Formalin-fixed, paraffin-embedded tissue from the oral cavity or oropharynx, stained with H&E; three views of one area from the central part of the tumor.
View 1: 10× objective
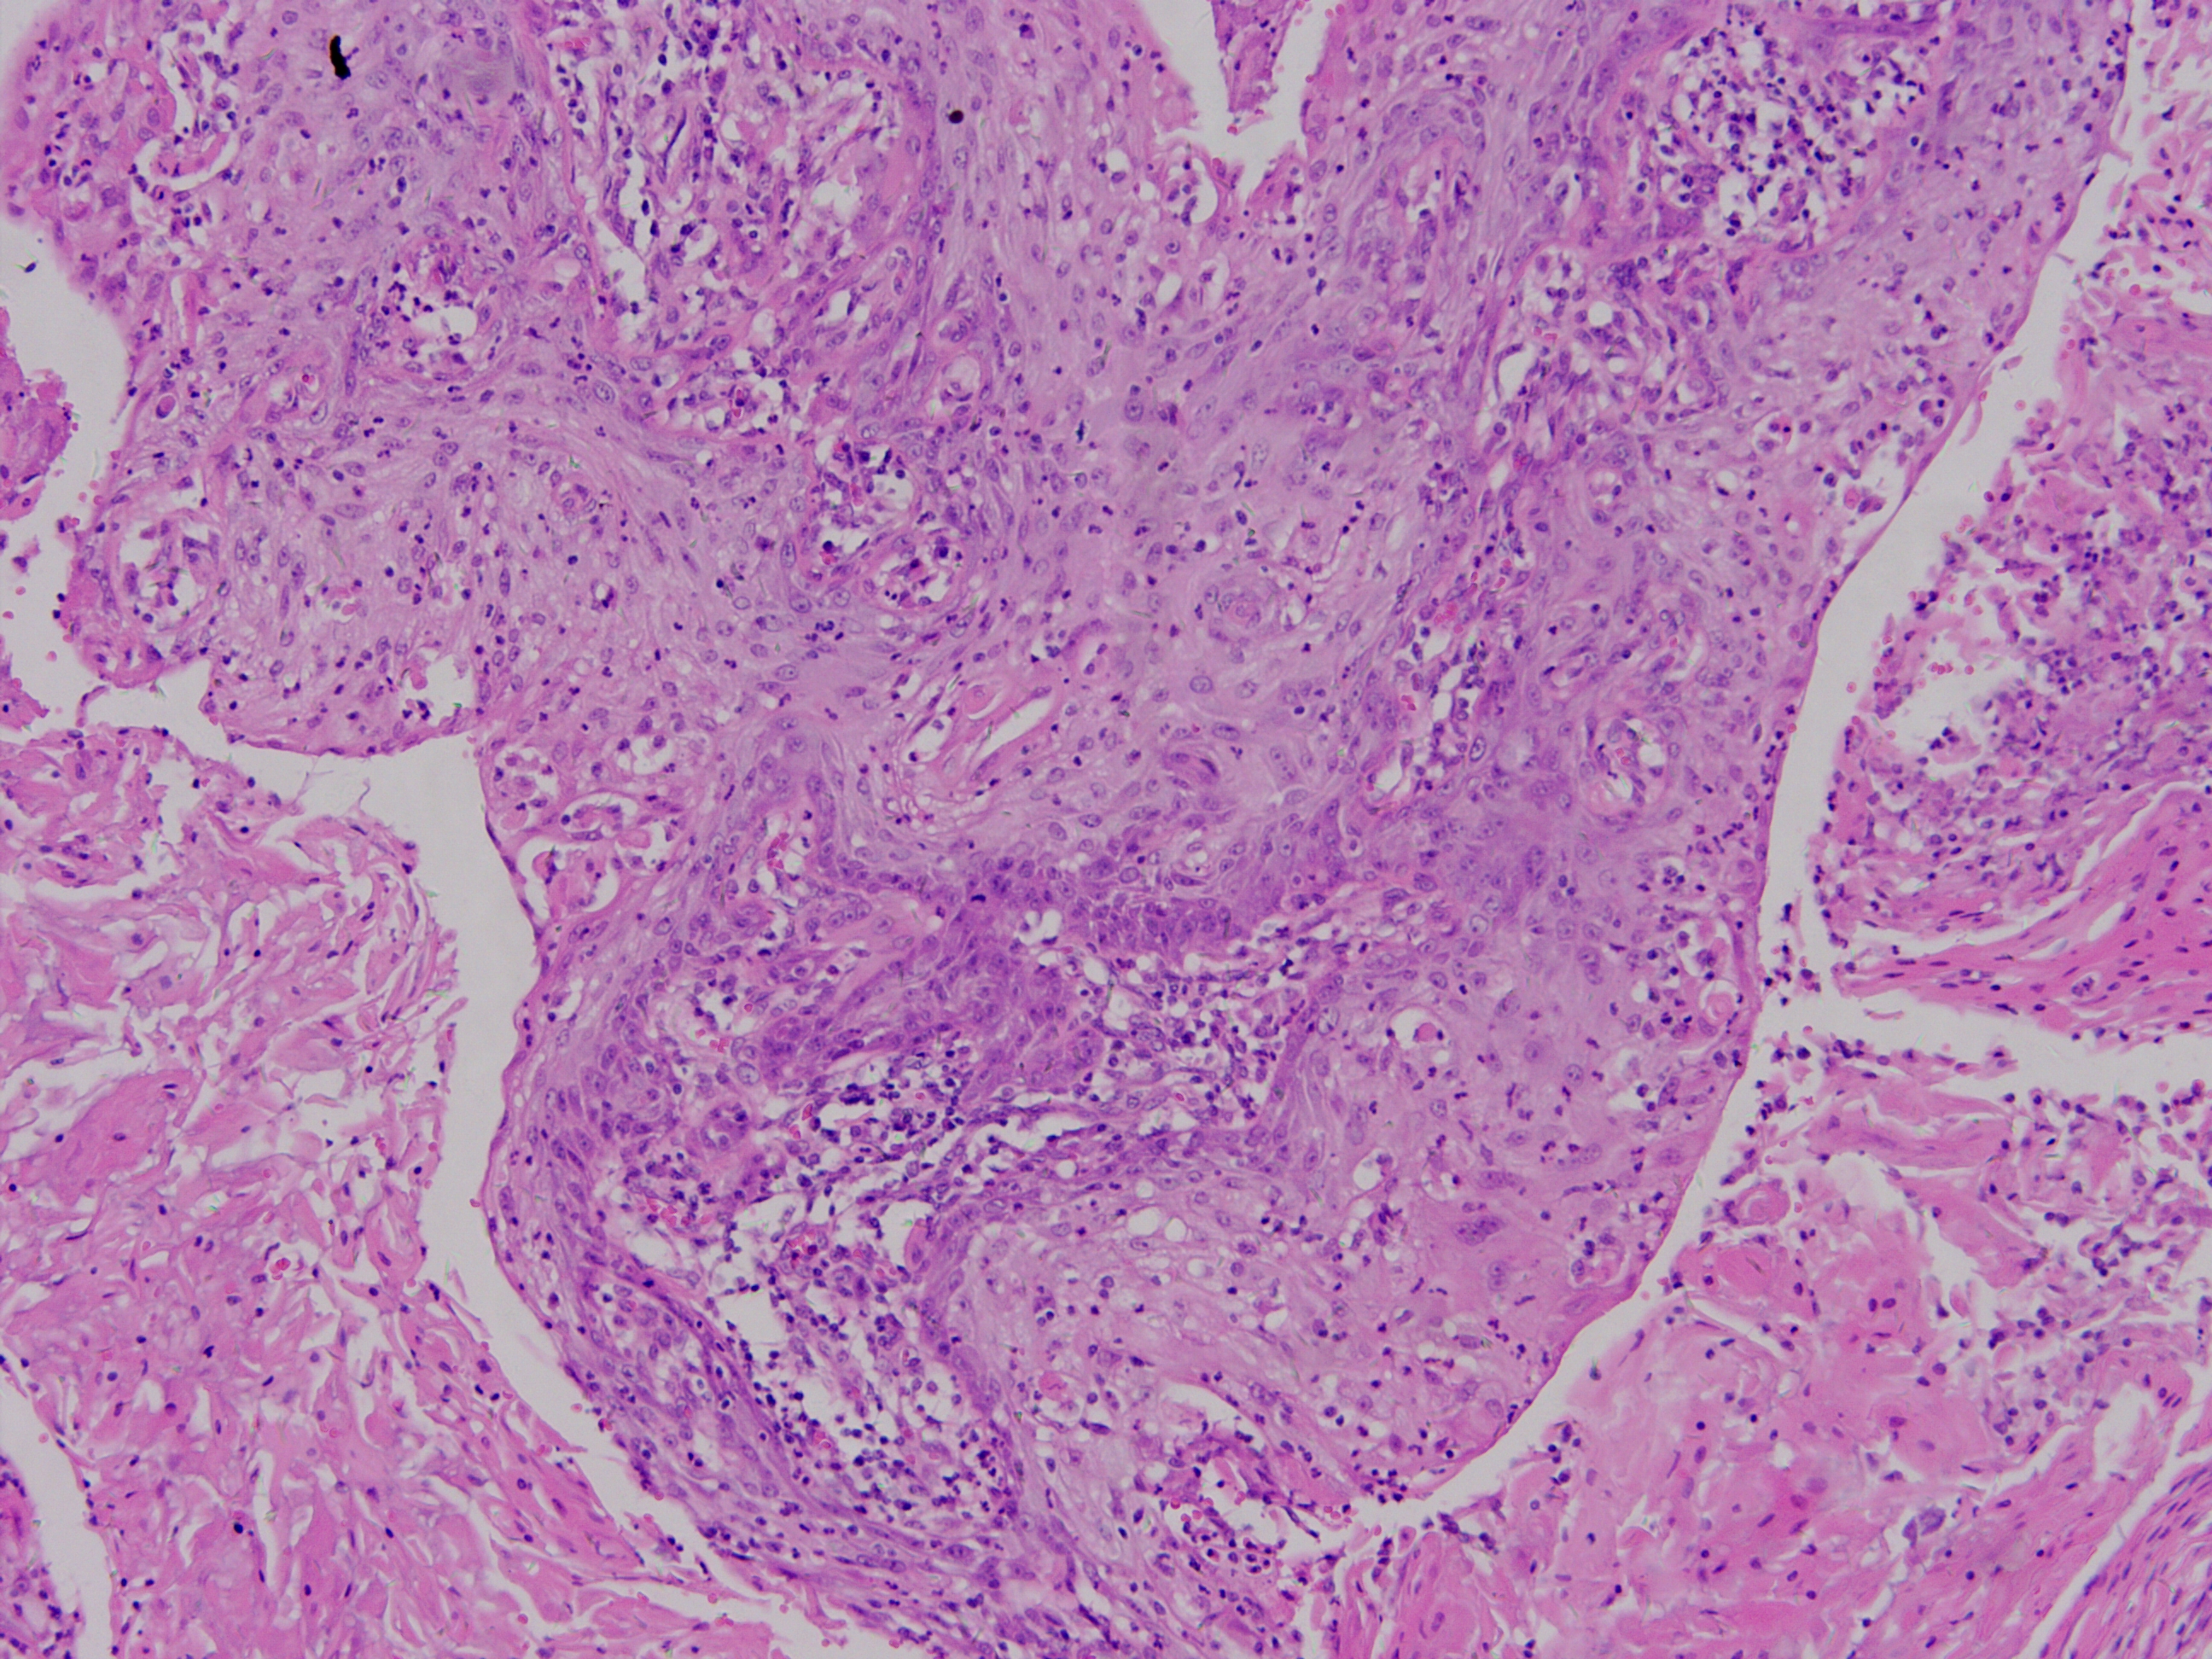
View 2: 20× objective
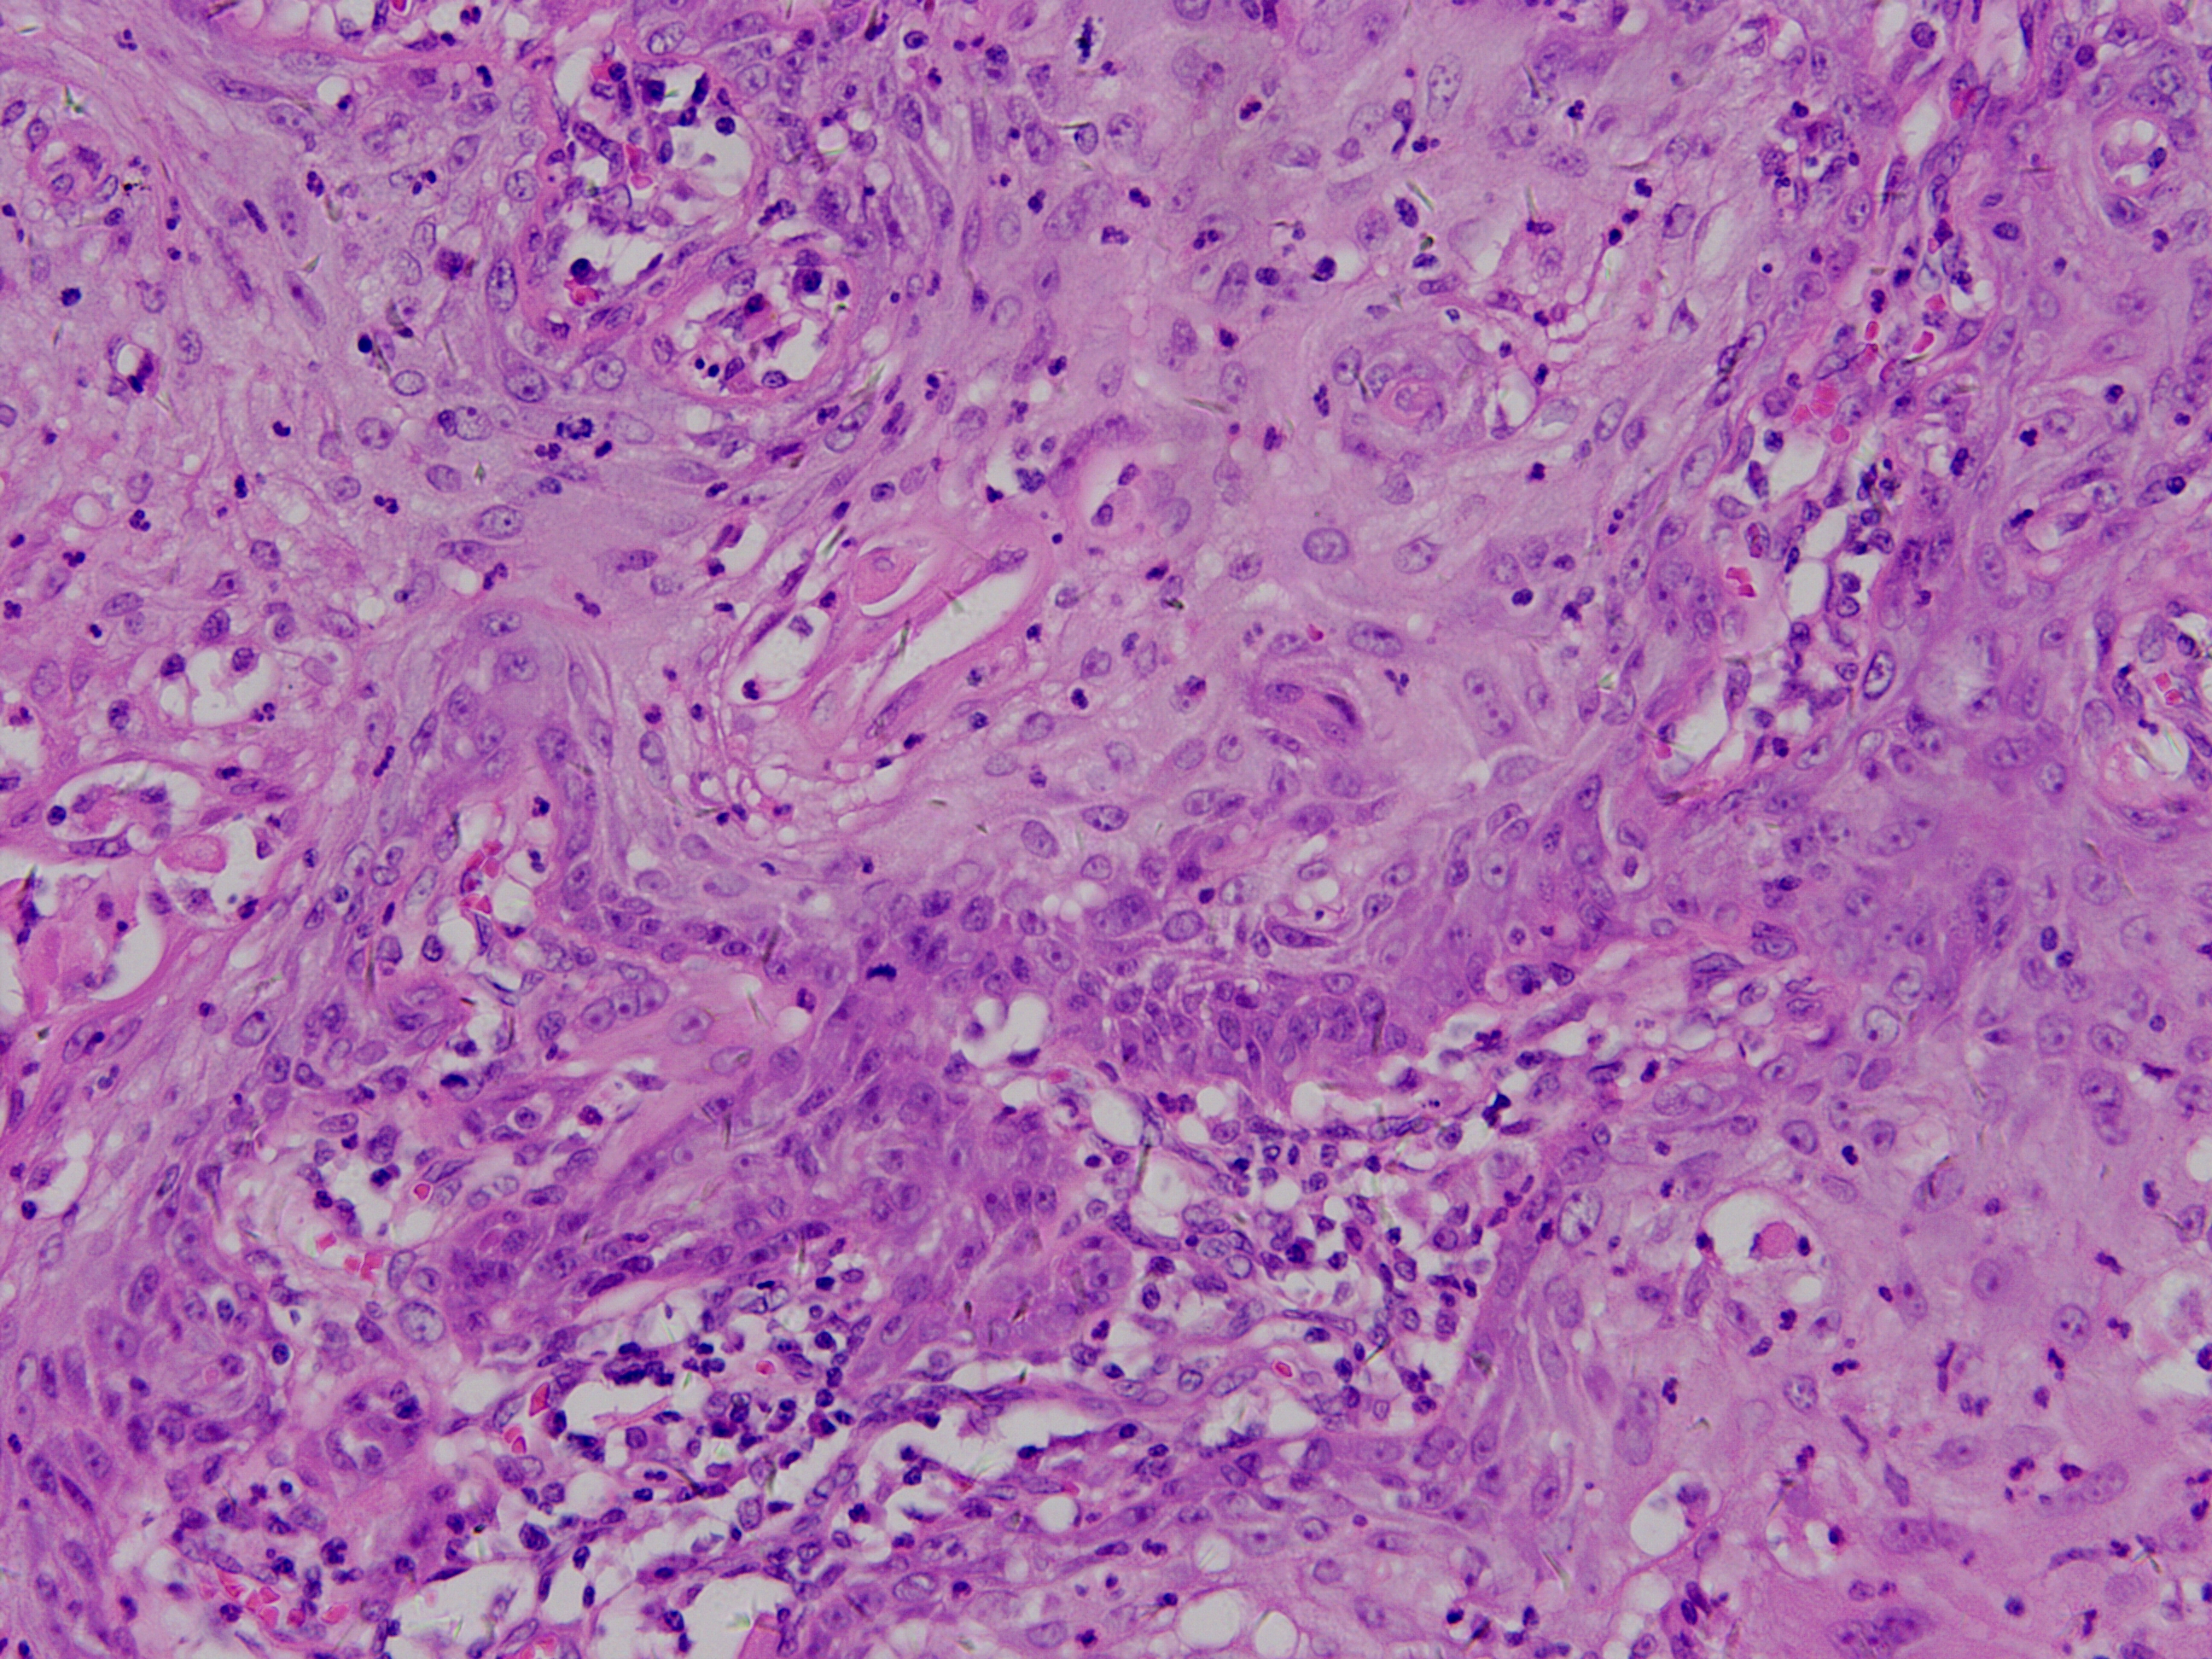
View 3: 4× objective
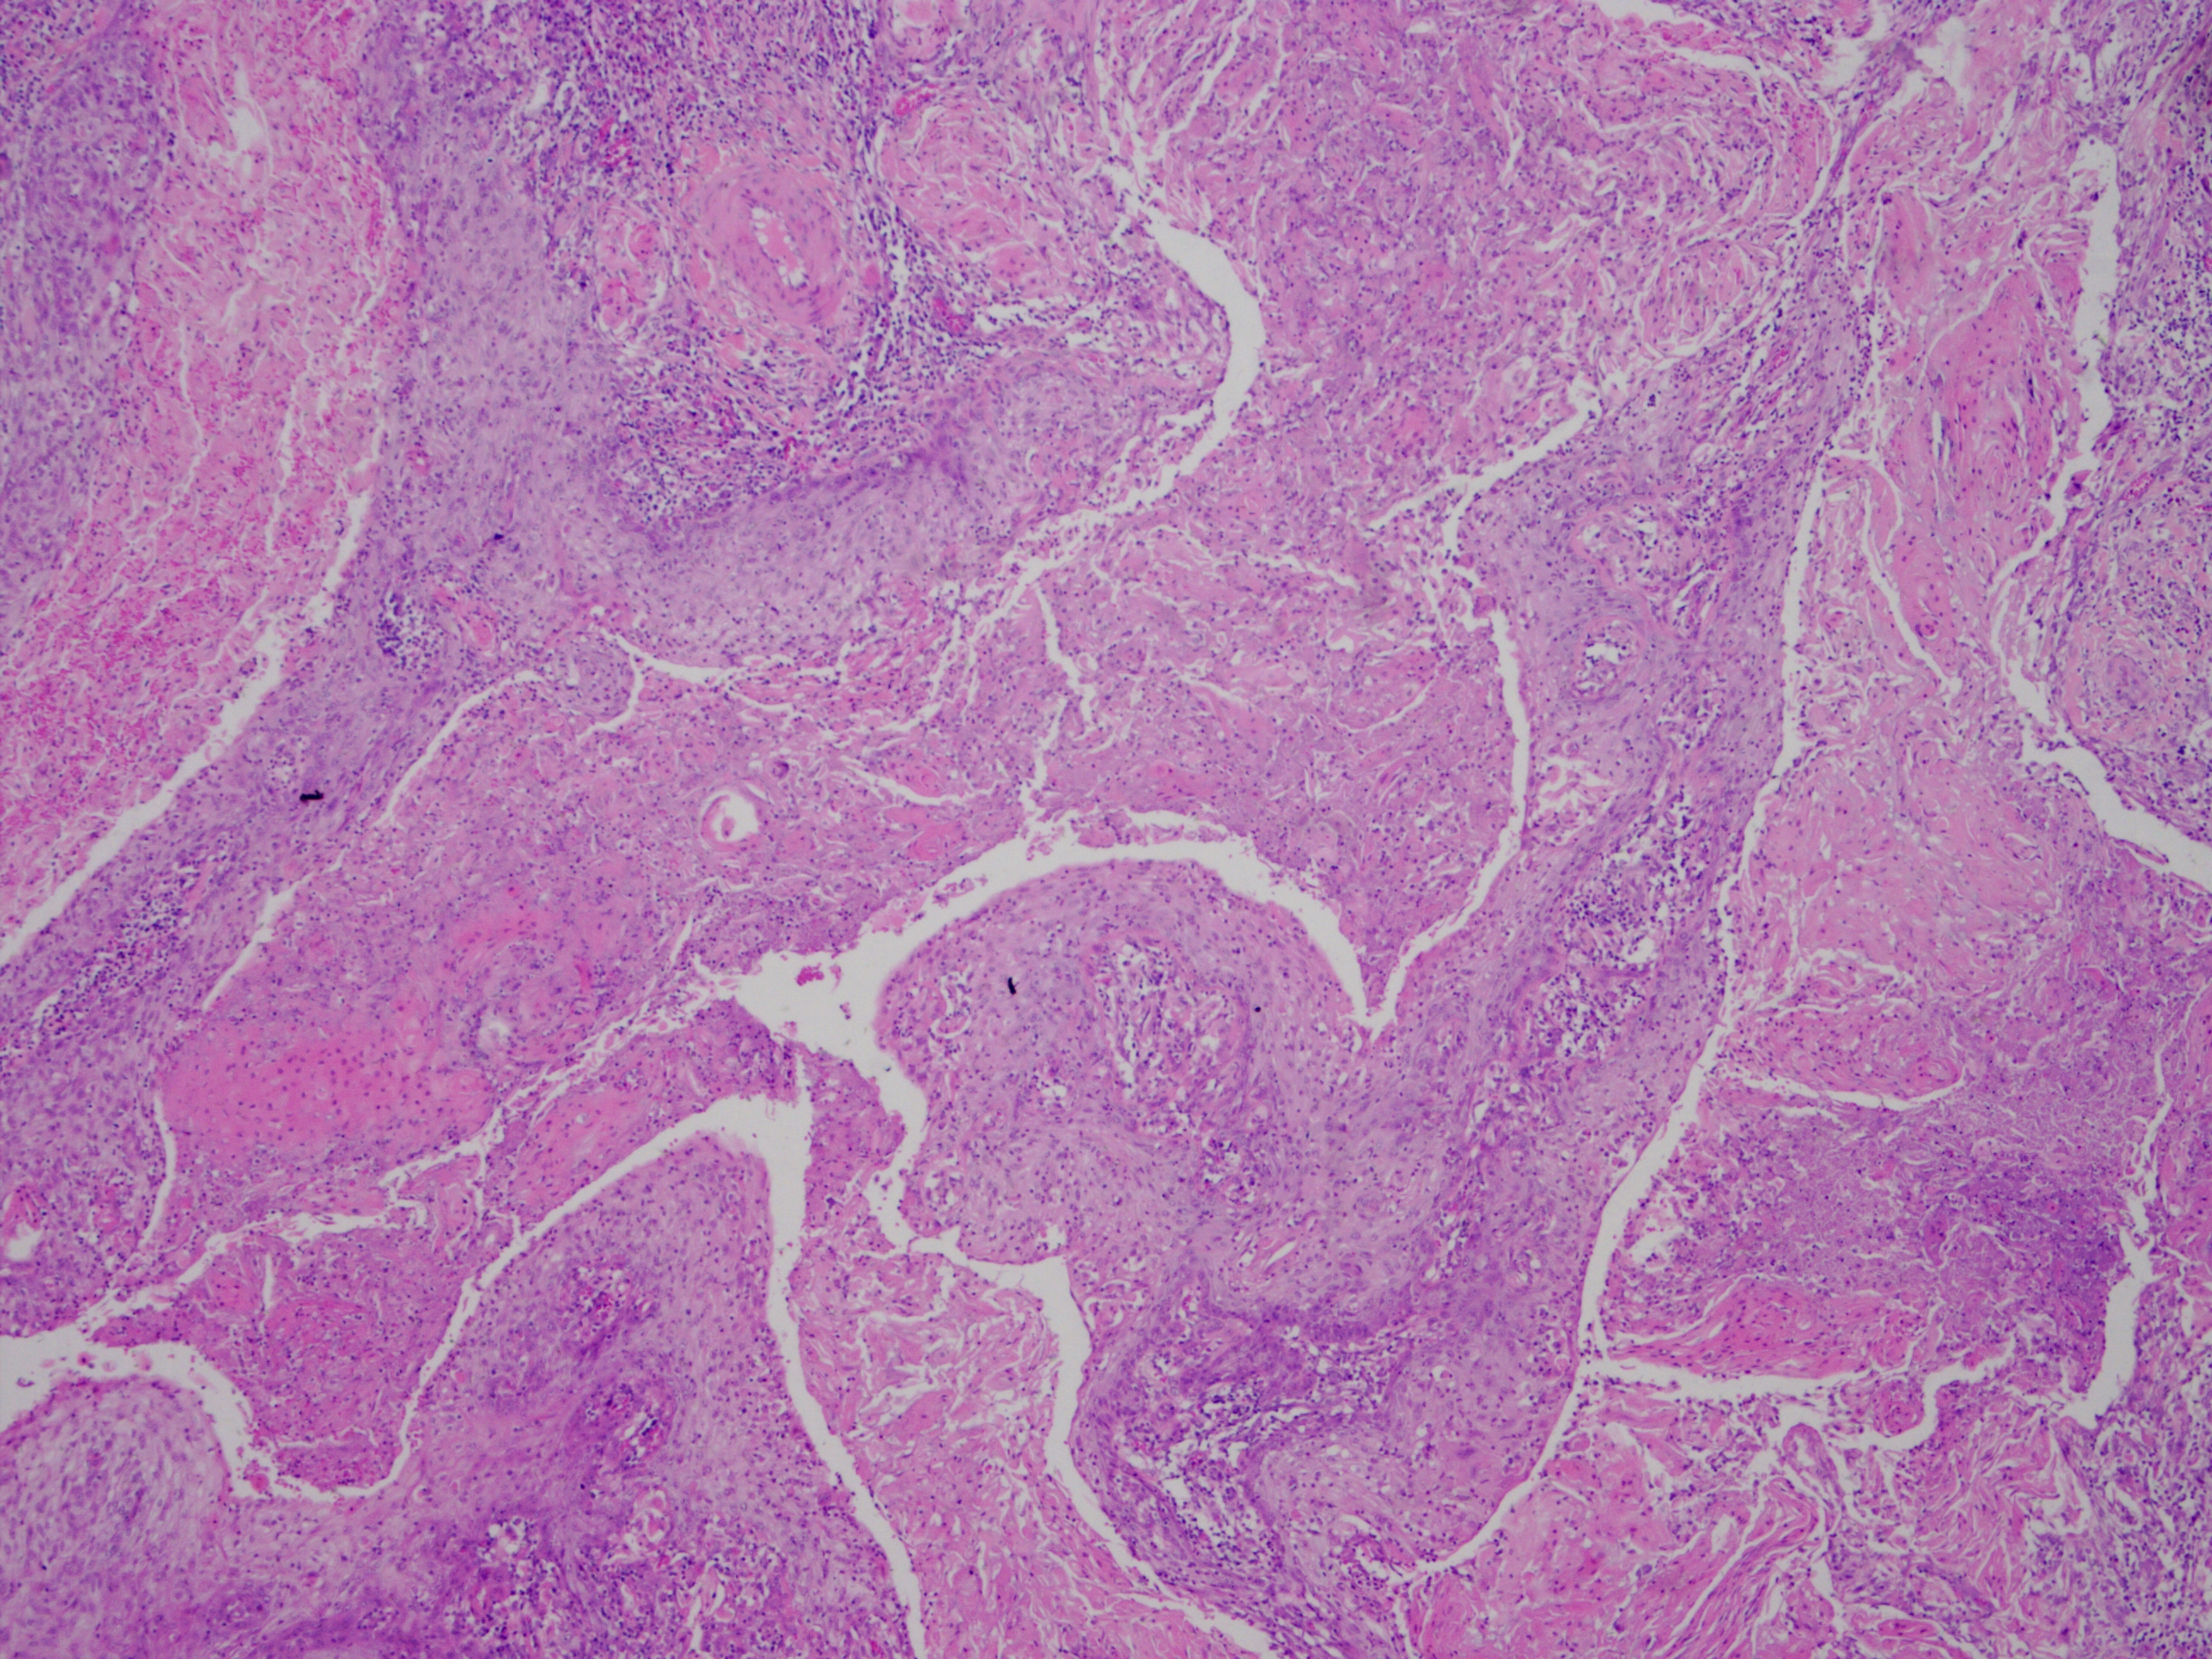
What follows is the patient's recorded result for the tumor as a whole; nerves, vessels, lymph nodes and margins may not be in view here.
The patient's tumor was reported as well differentiated squamous cell carcinoma (G1). No evidence of vascular invasion or perineural invasion is recorded. The surgical margin was recorded as clear of tumor.